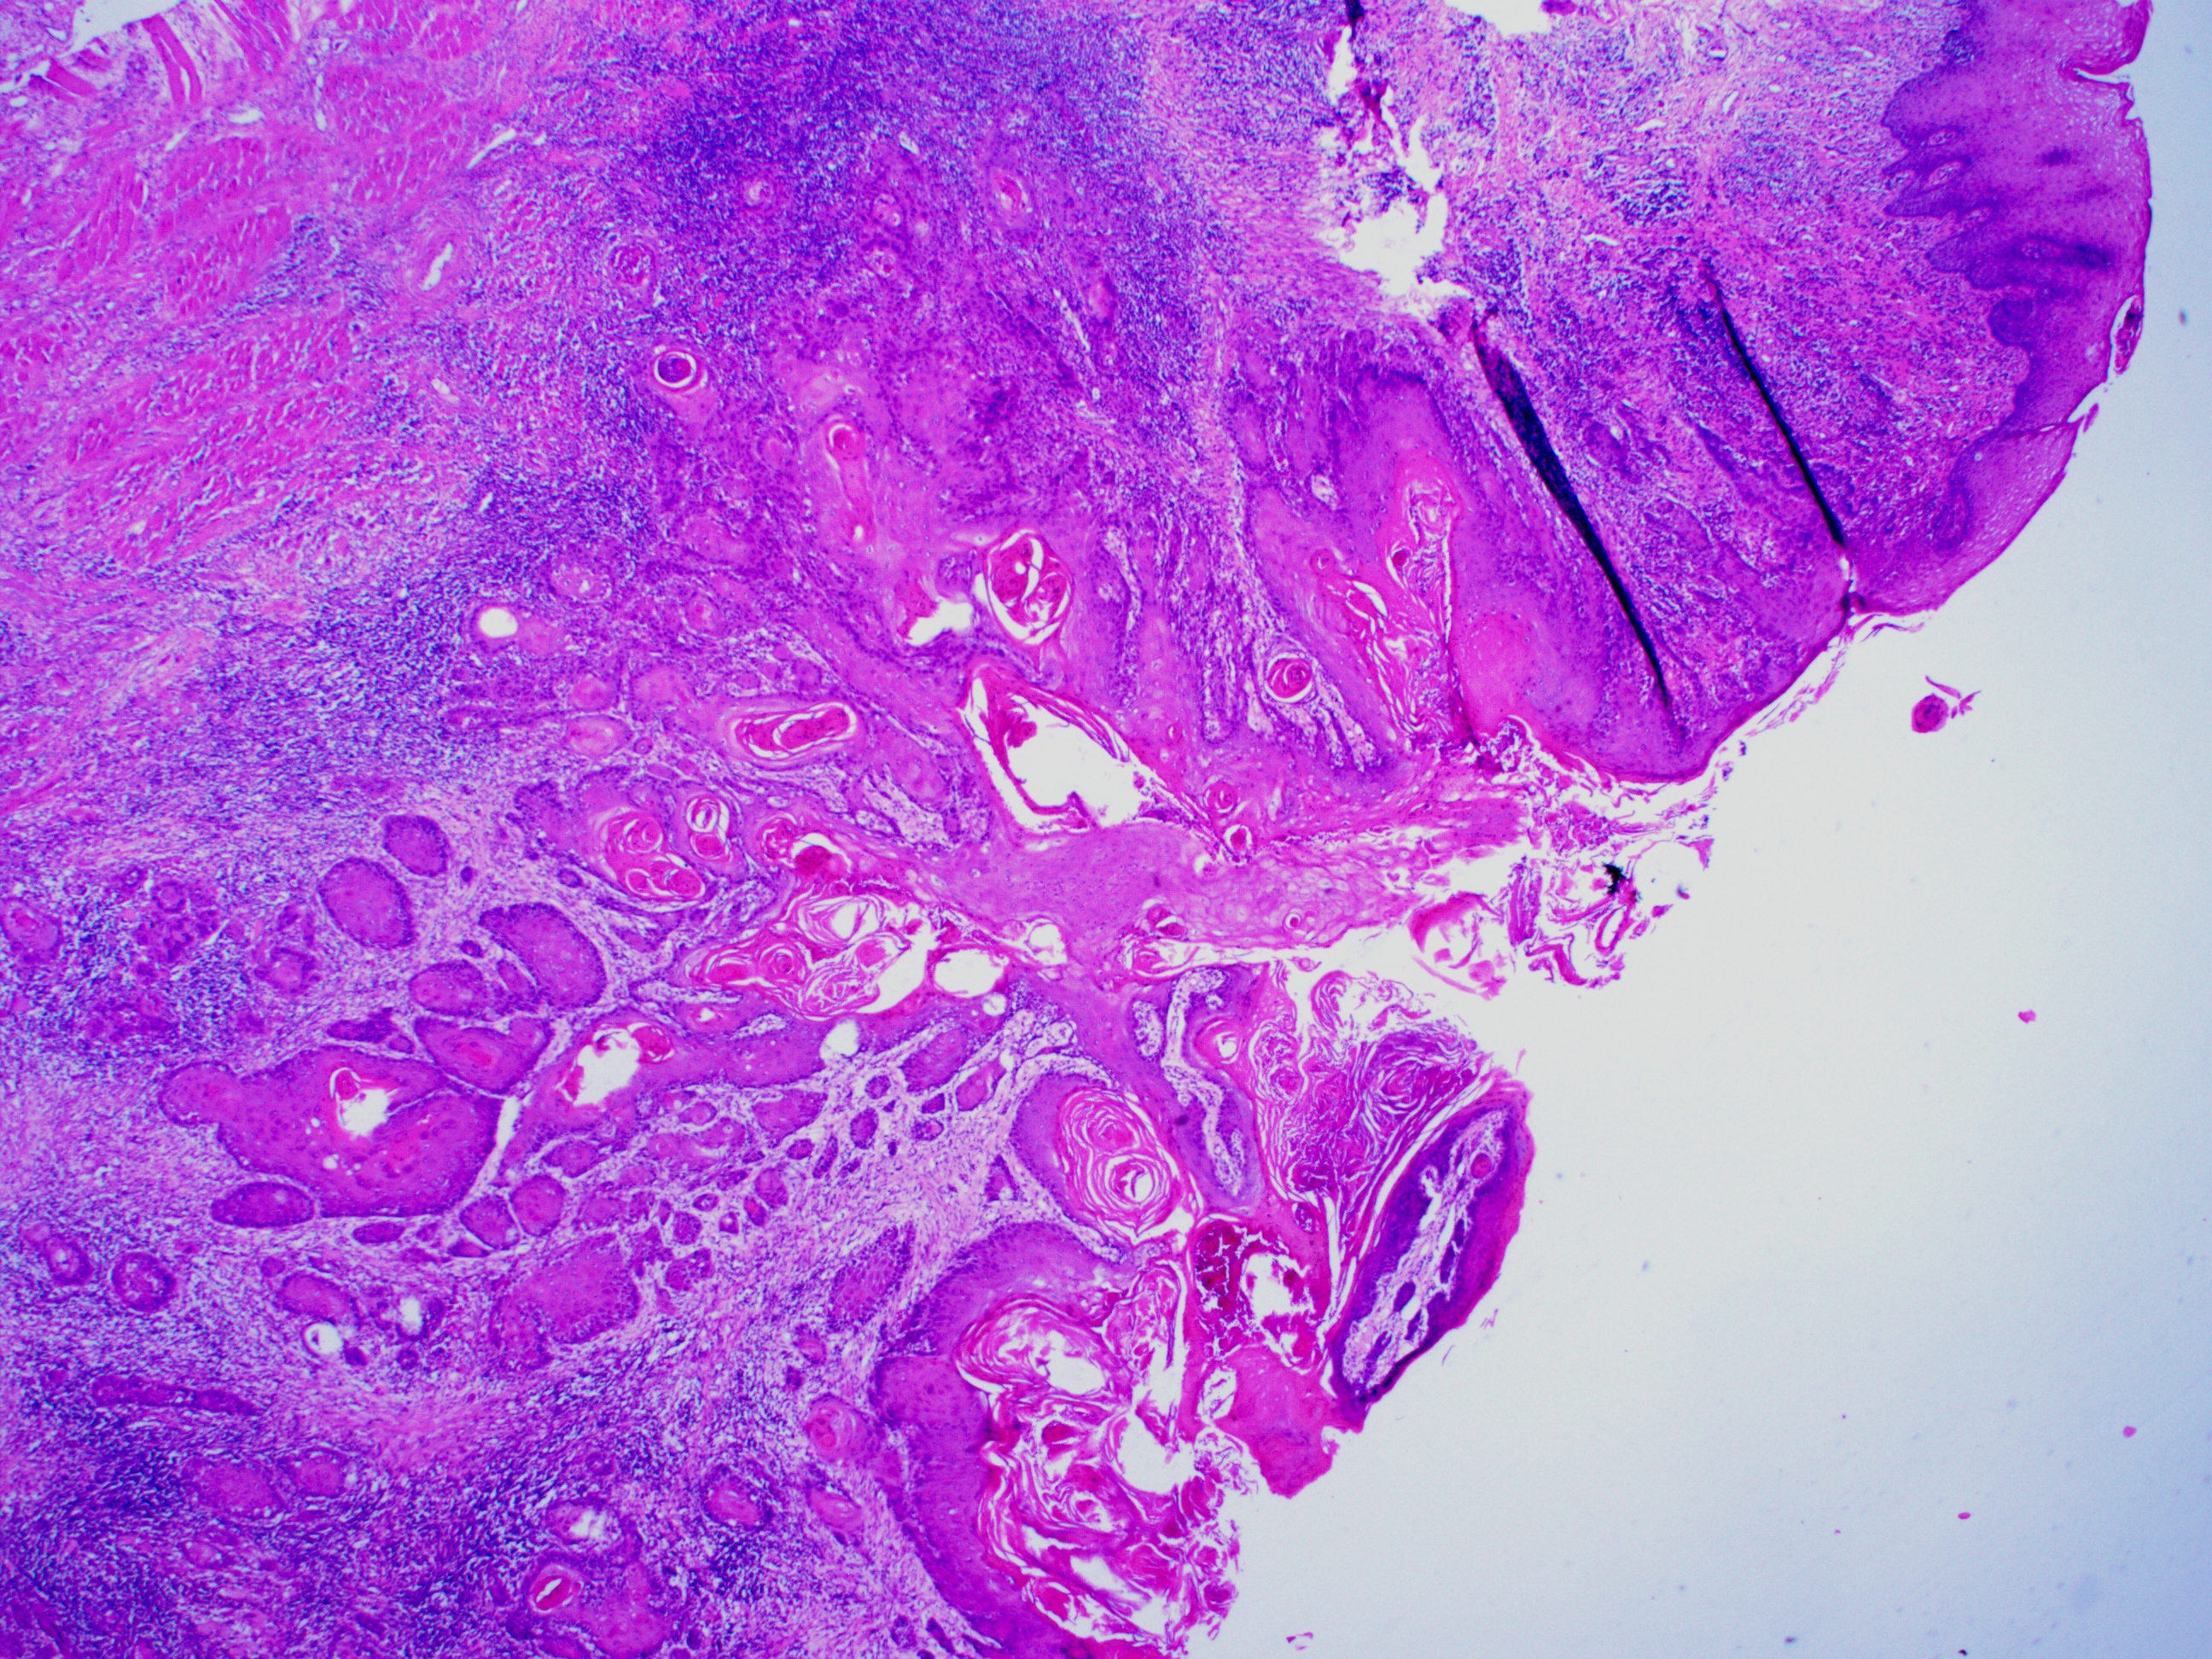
Figure 1. H&E, total magnification 20×.
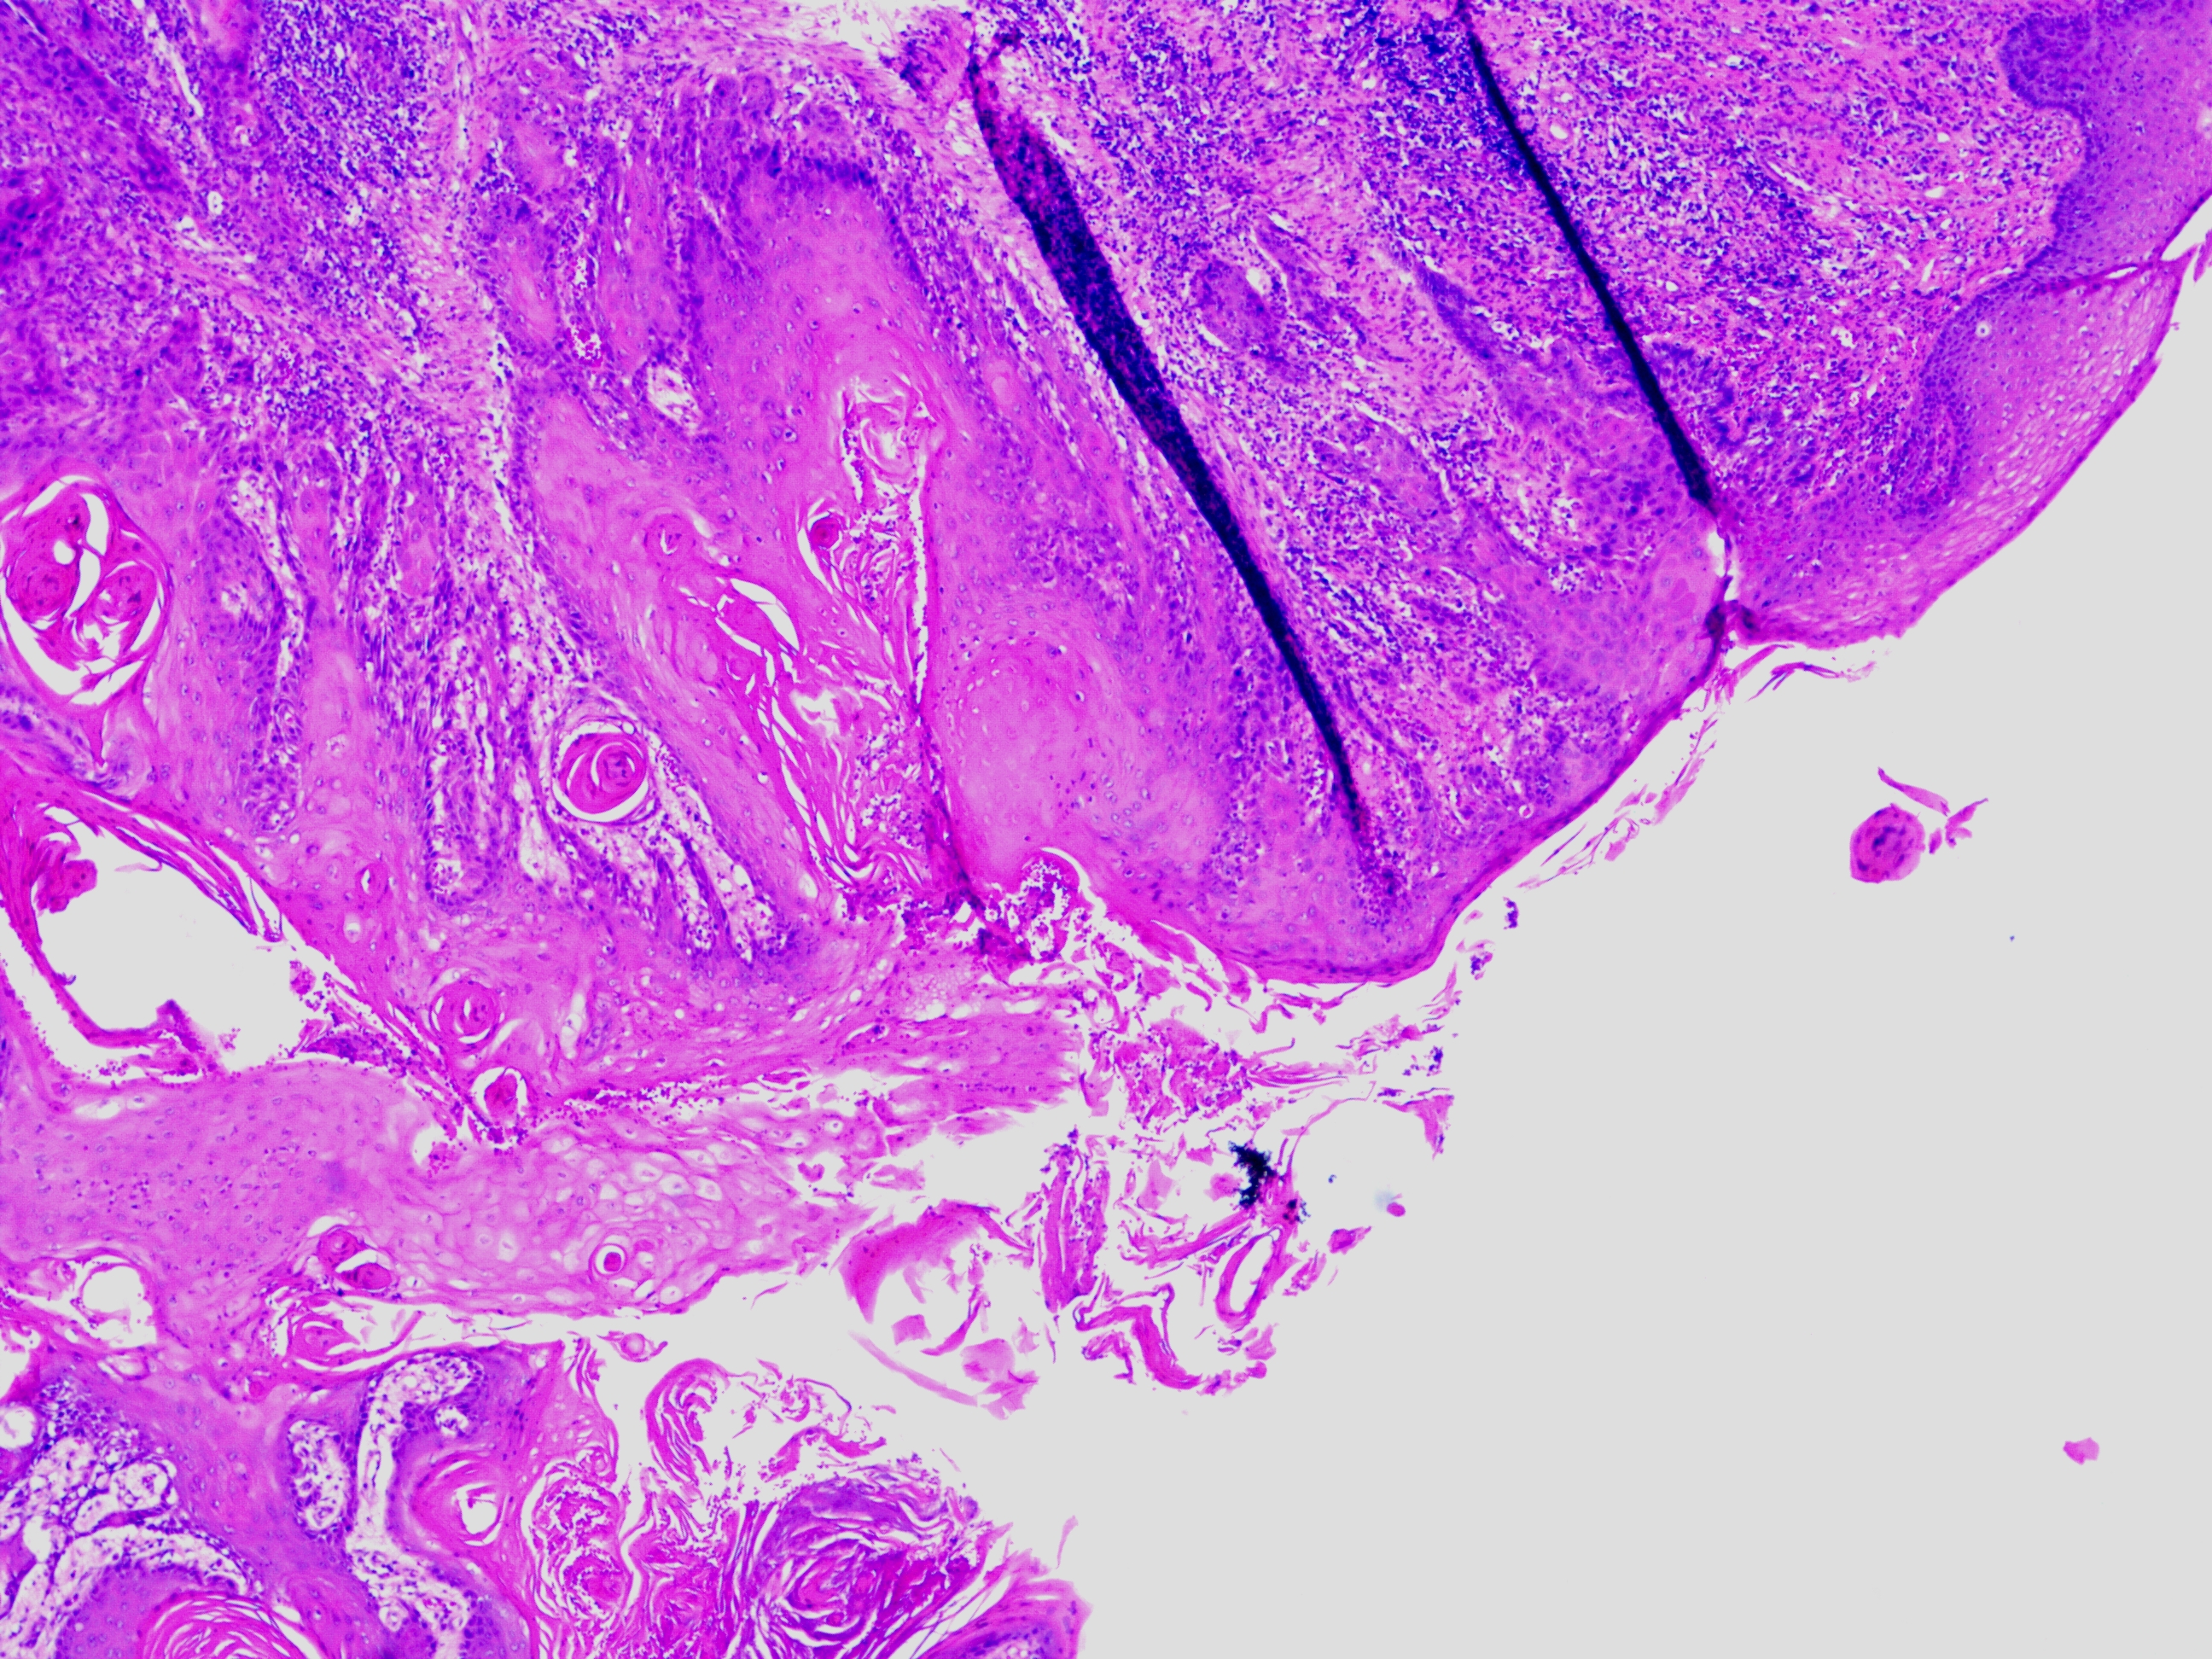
Figure 2. H&E, total magnification 40×.
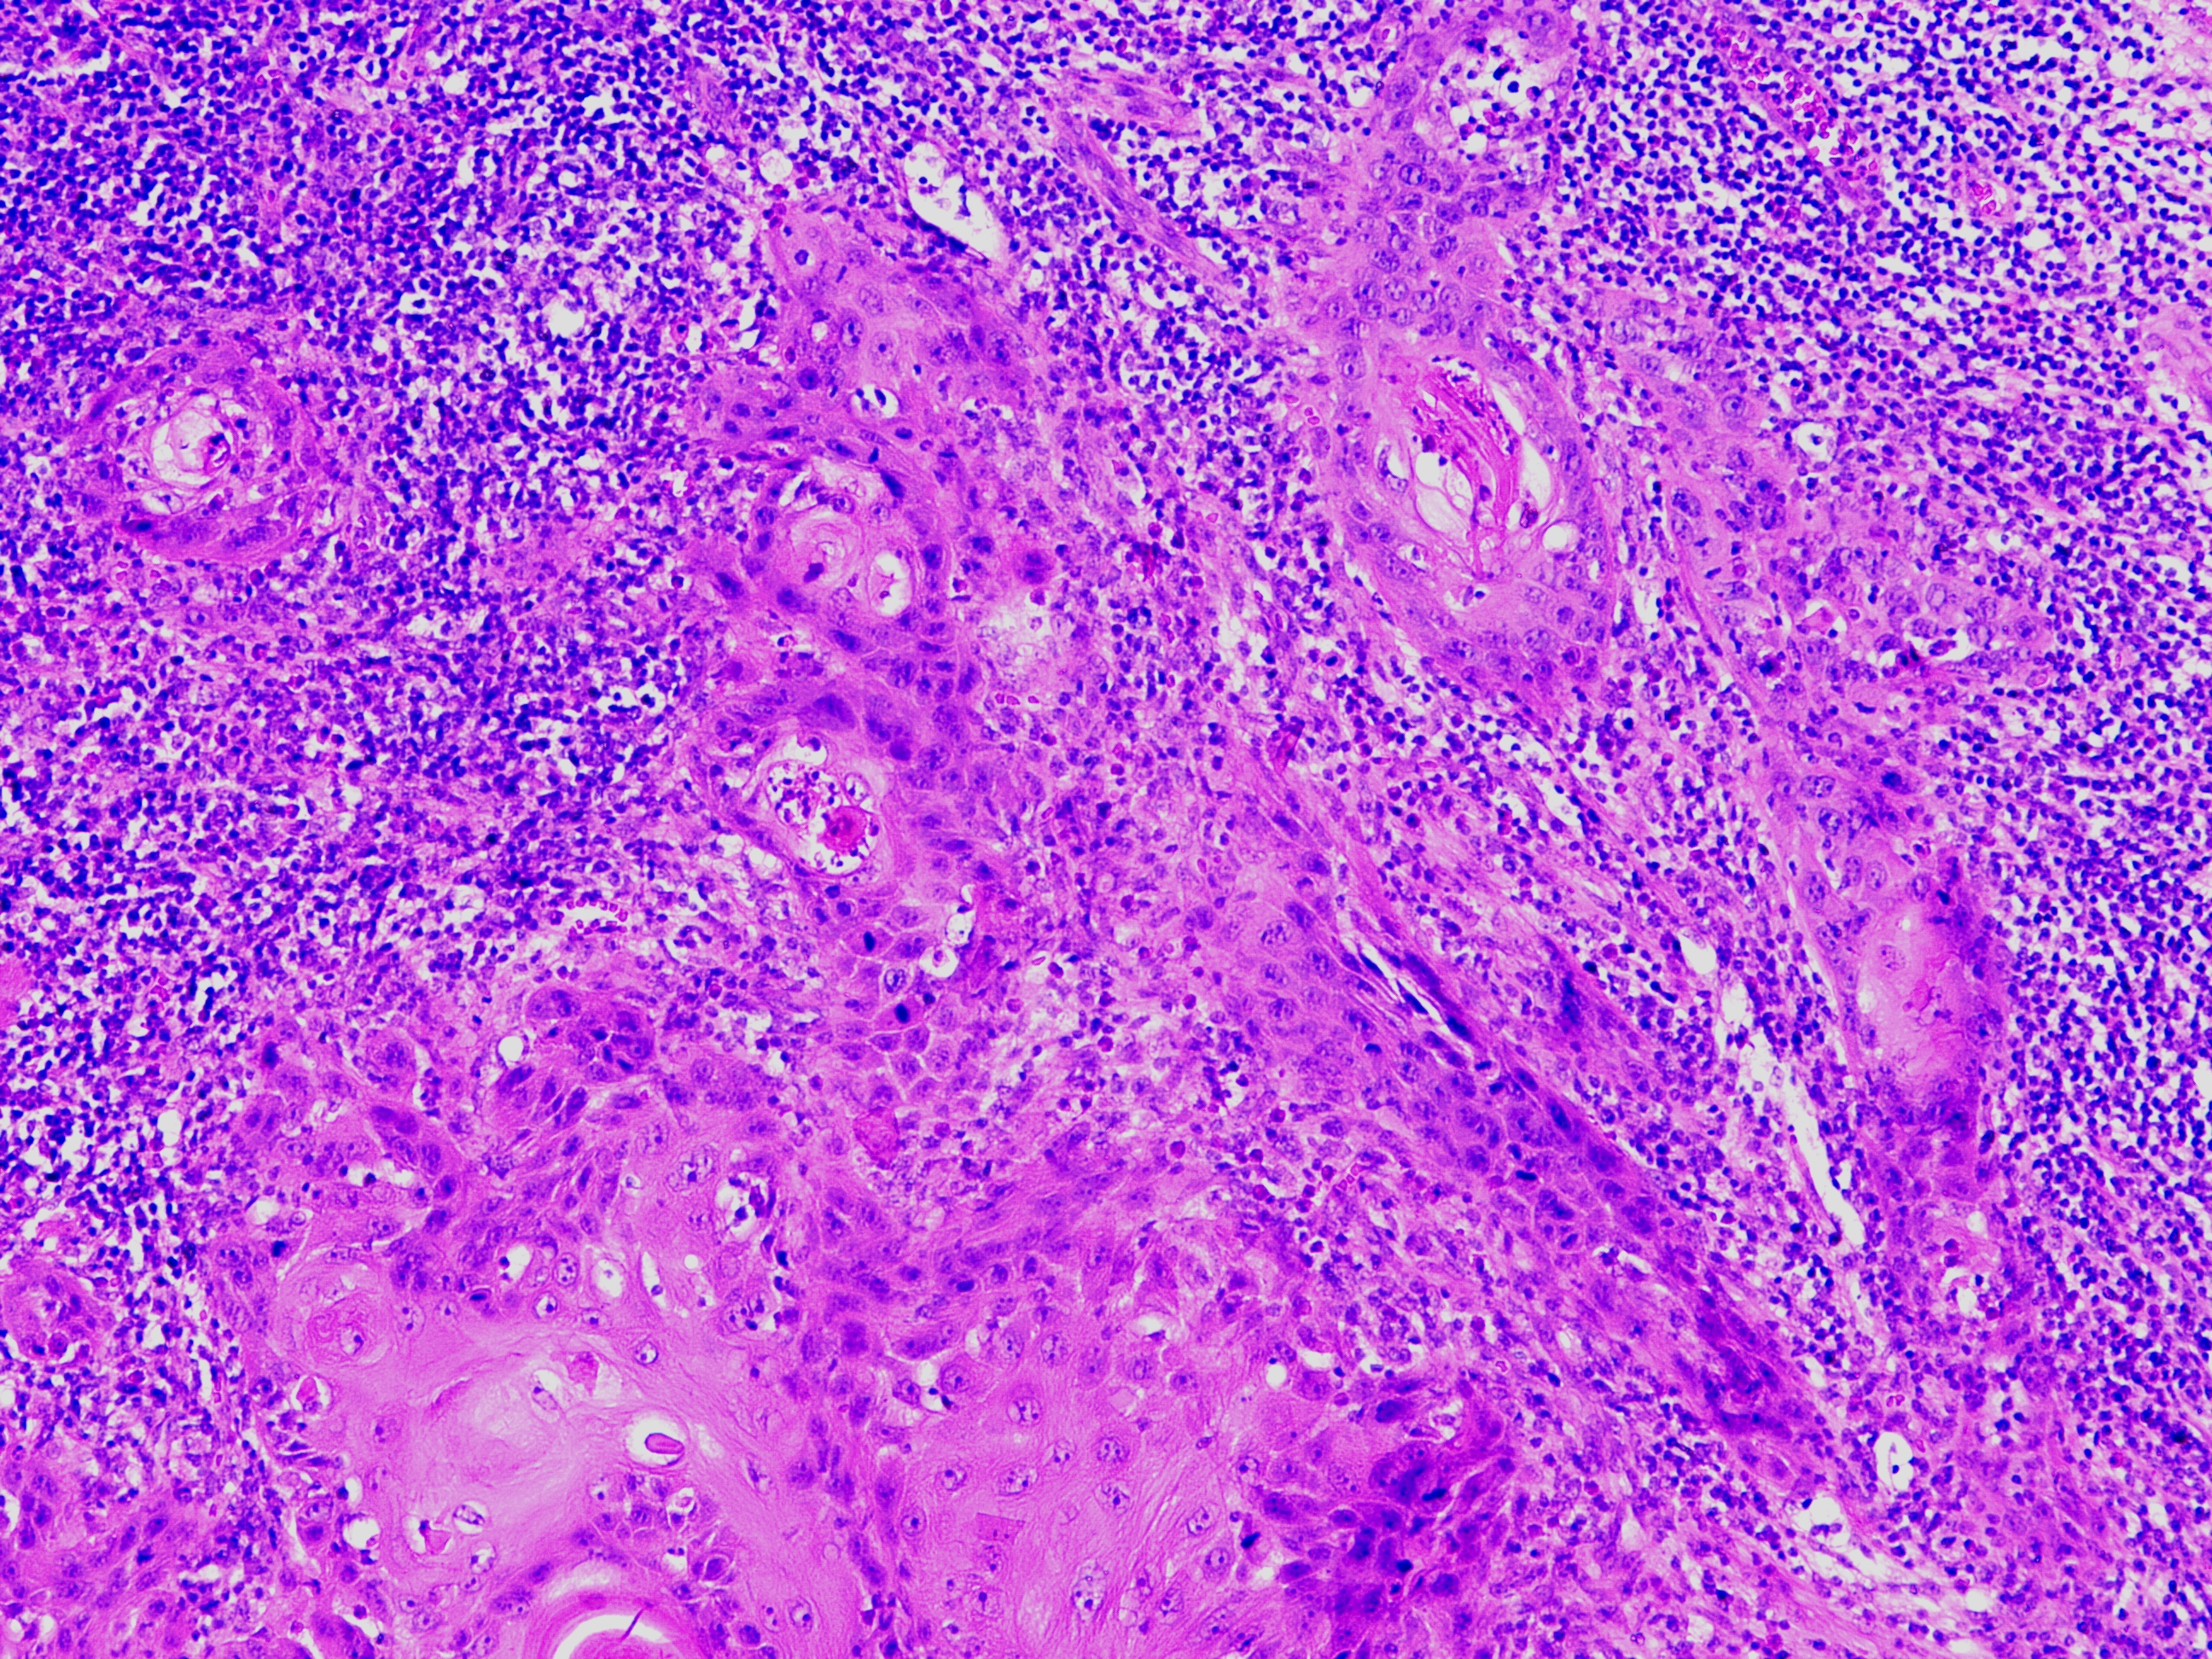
Figure 3. H&E, total magnification 100×.
Light microscopy, hematoxylin and eosin stain, tissue from the tongue. In view is the lesion.
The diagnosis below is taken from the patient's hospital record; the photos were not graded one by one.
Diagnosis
Moderately differentiated squamous cell carcinoma of the tongue.